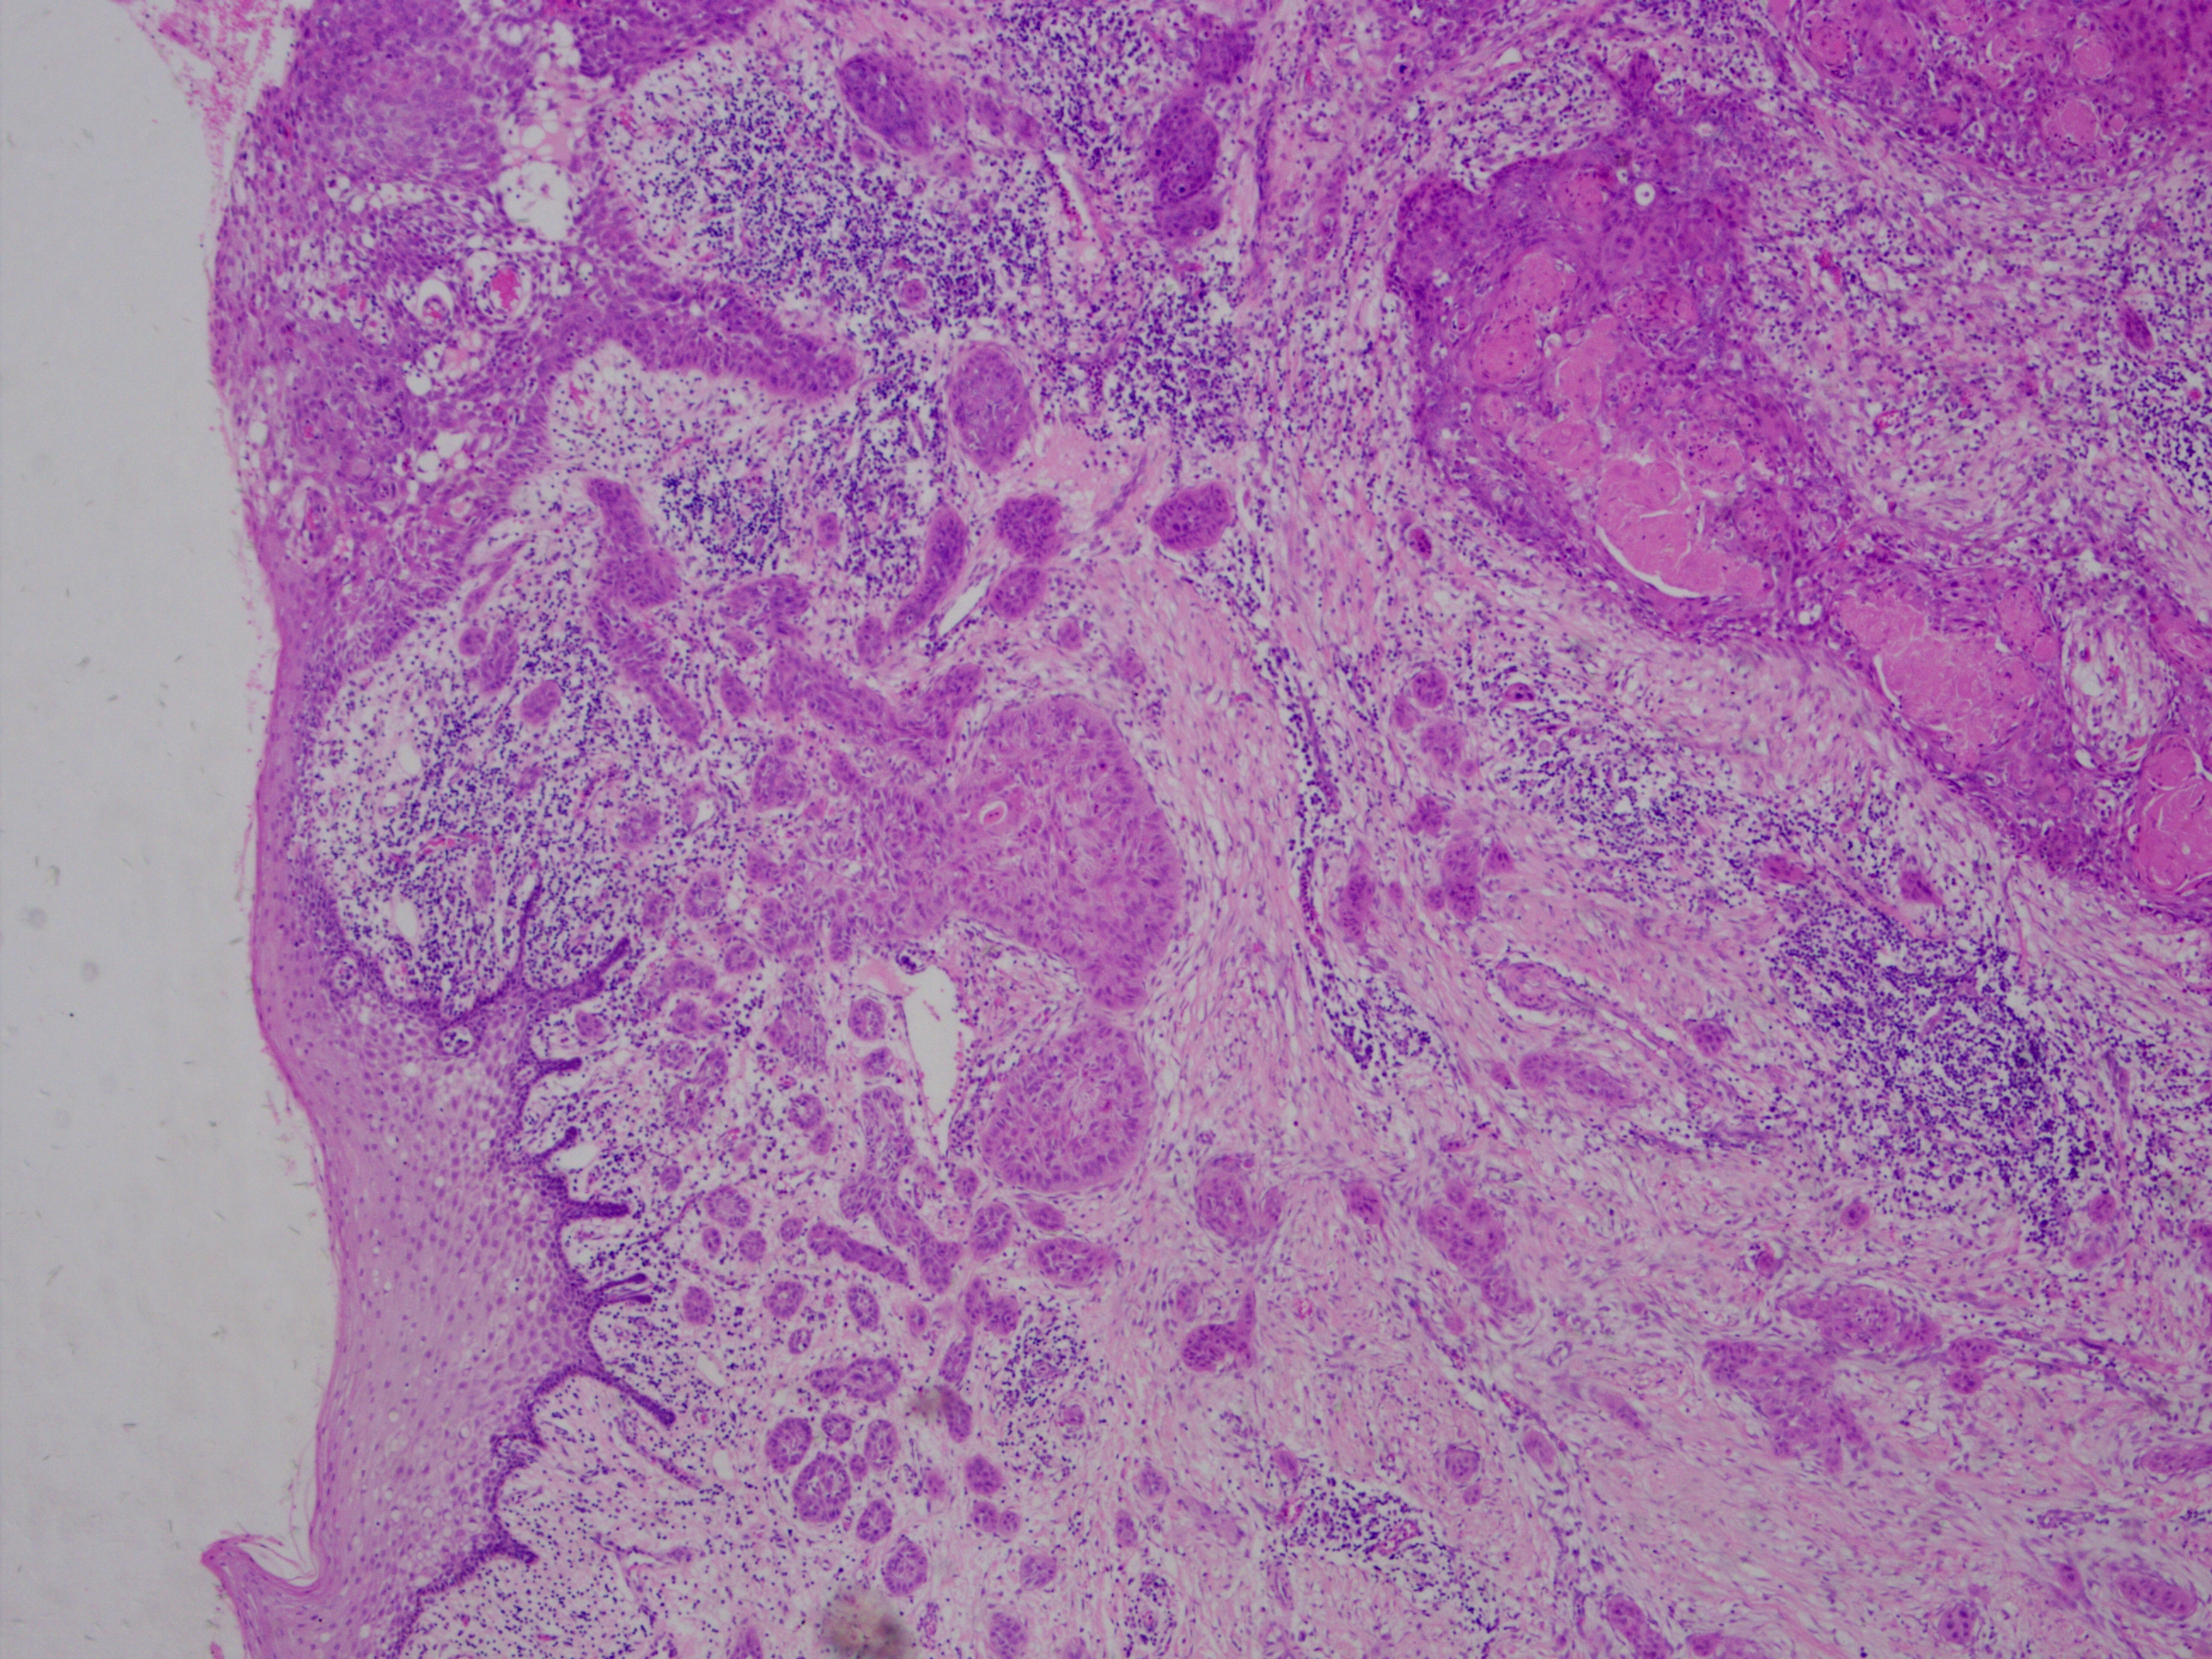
Above: total magnification 40×.
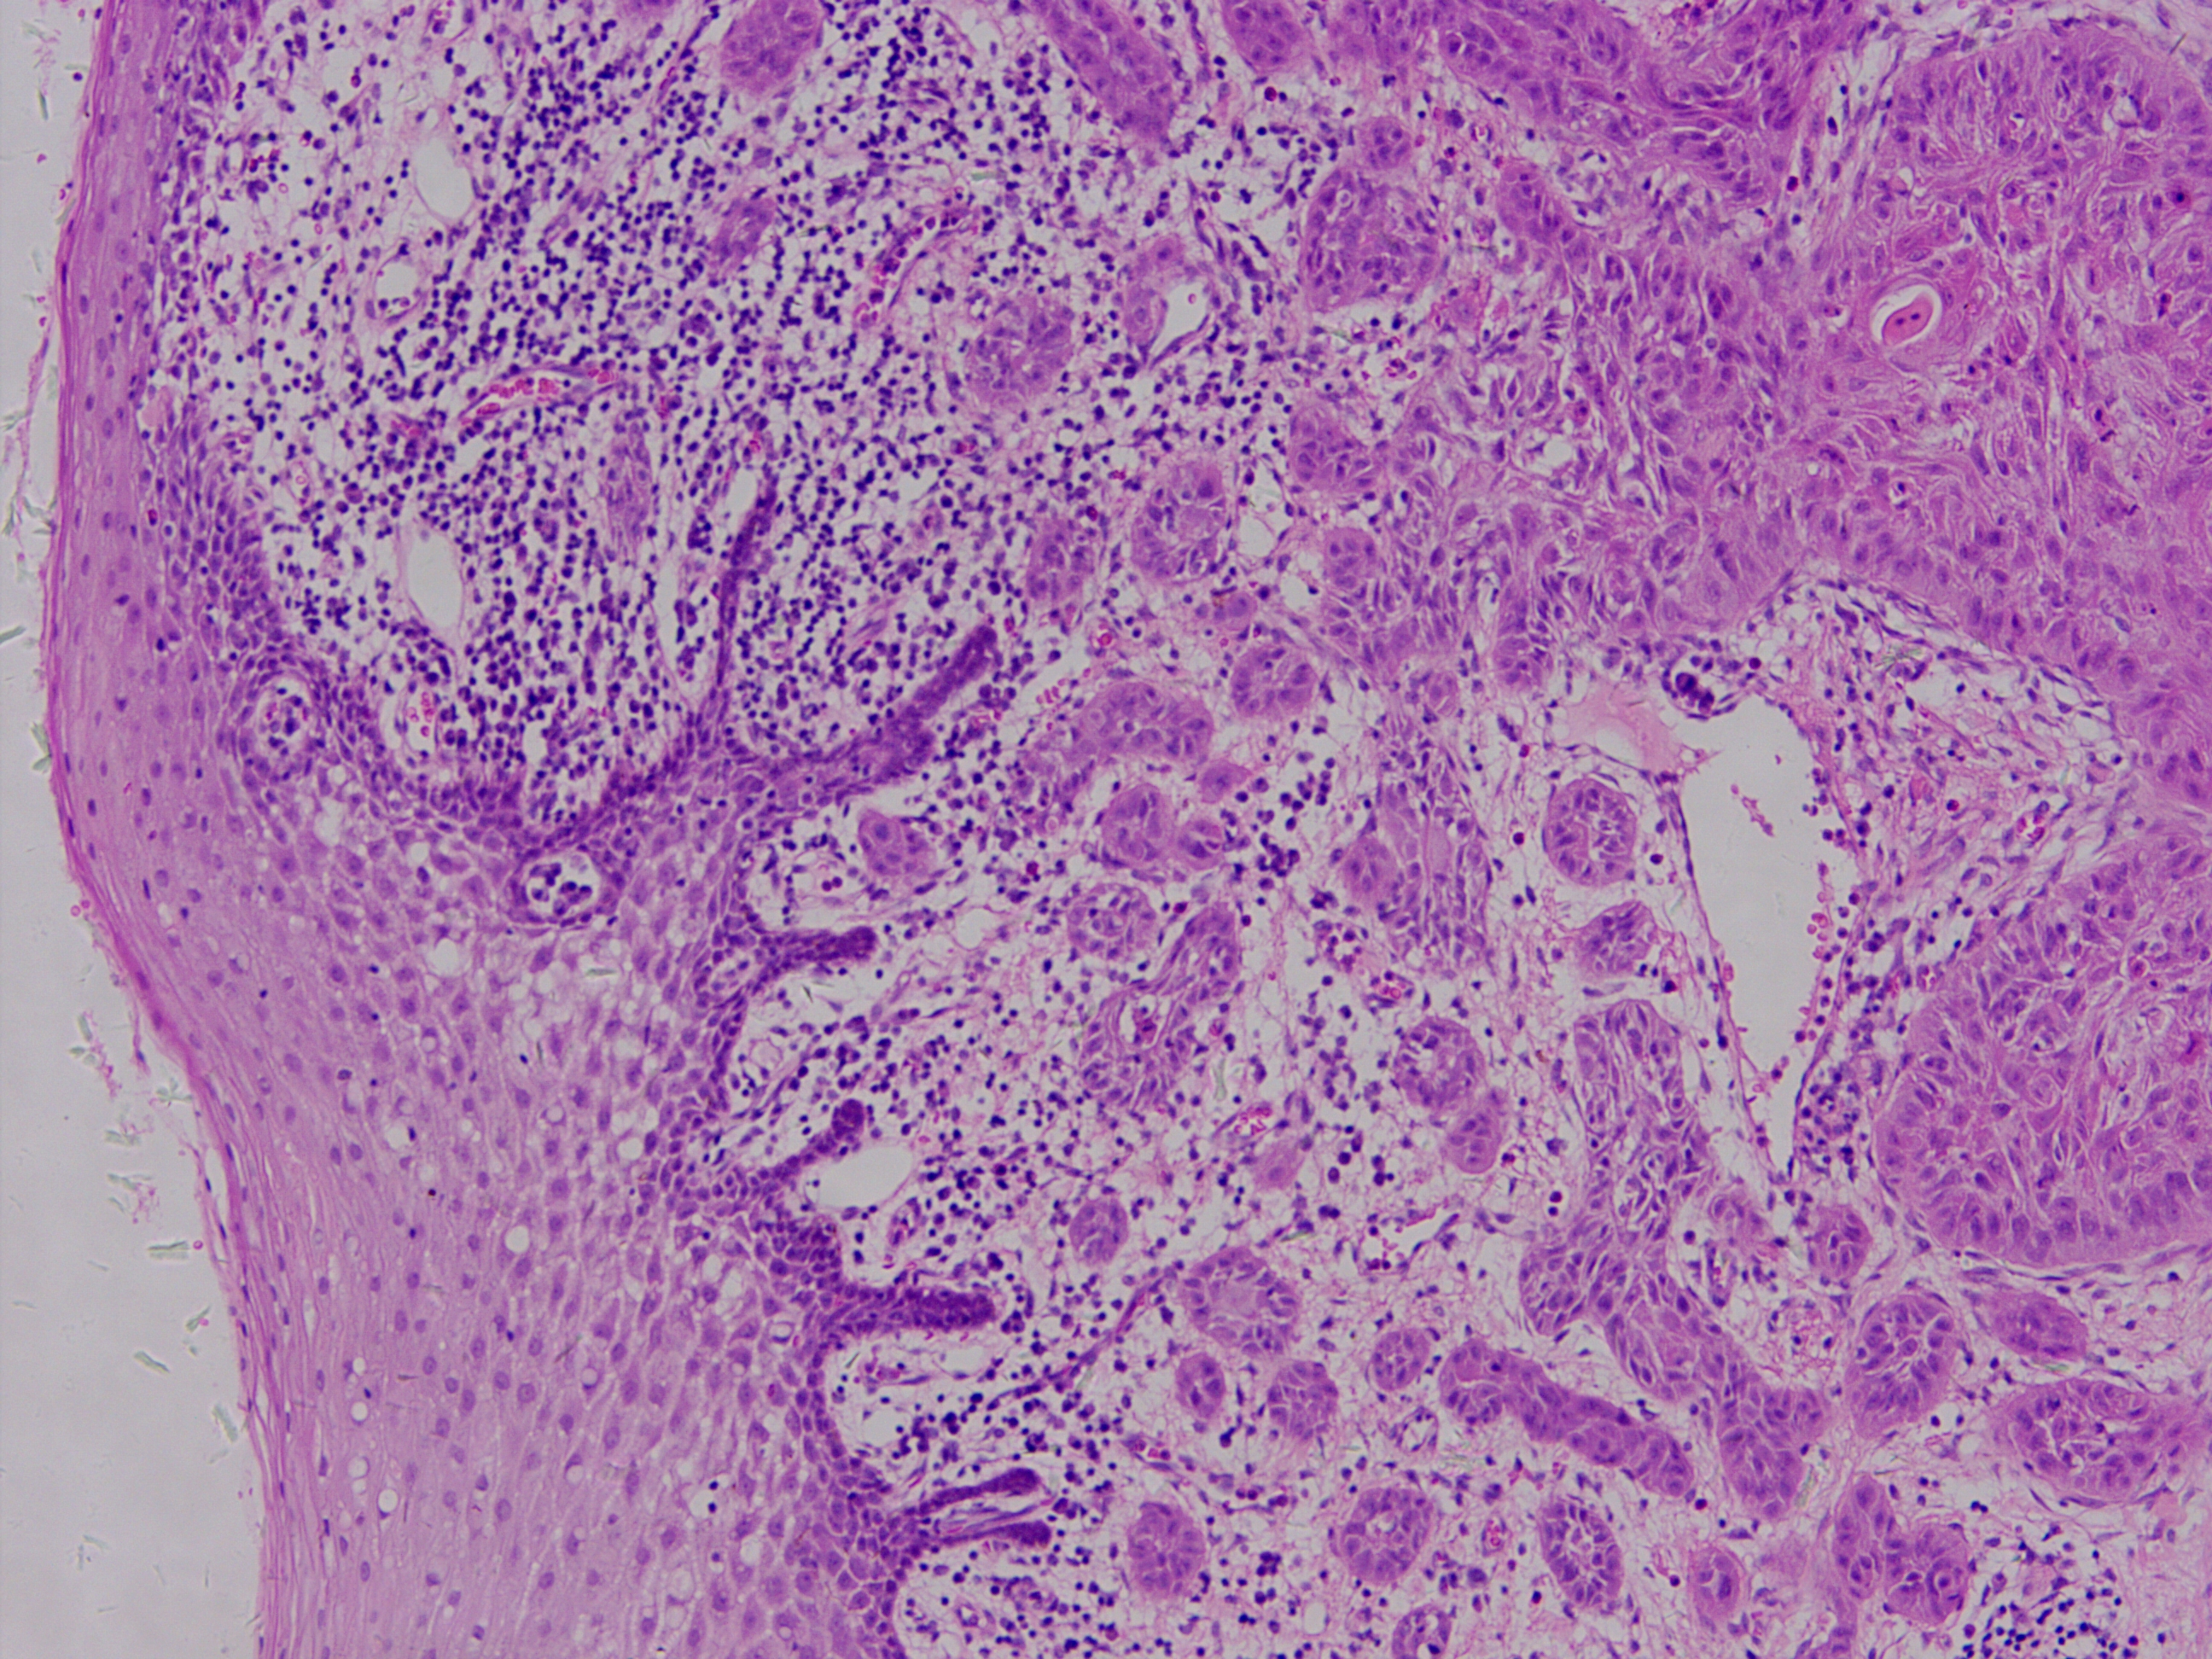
Above: total magnification 100×.
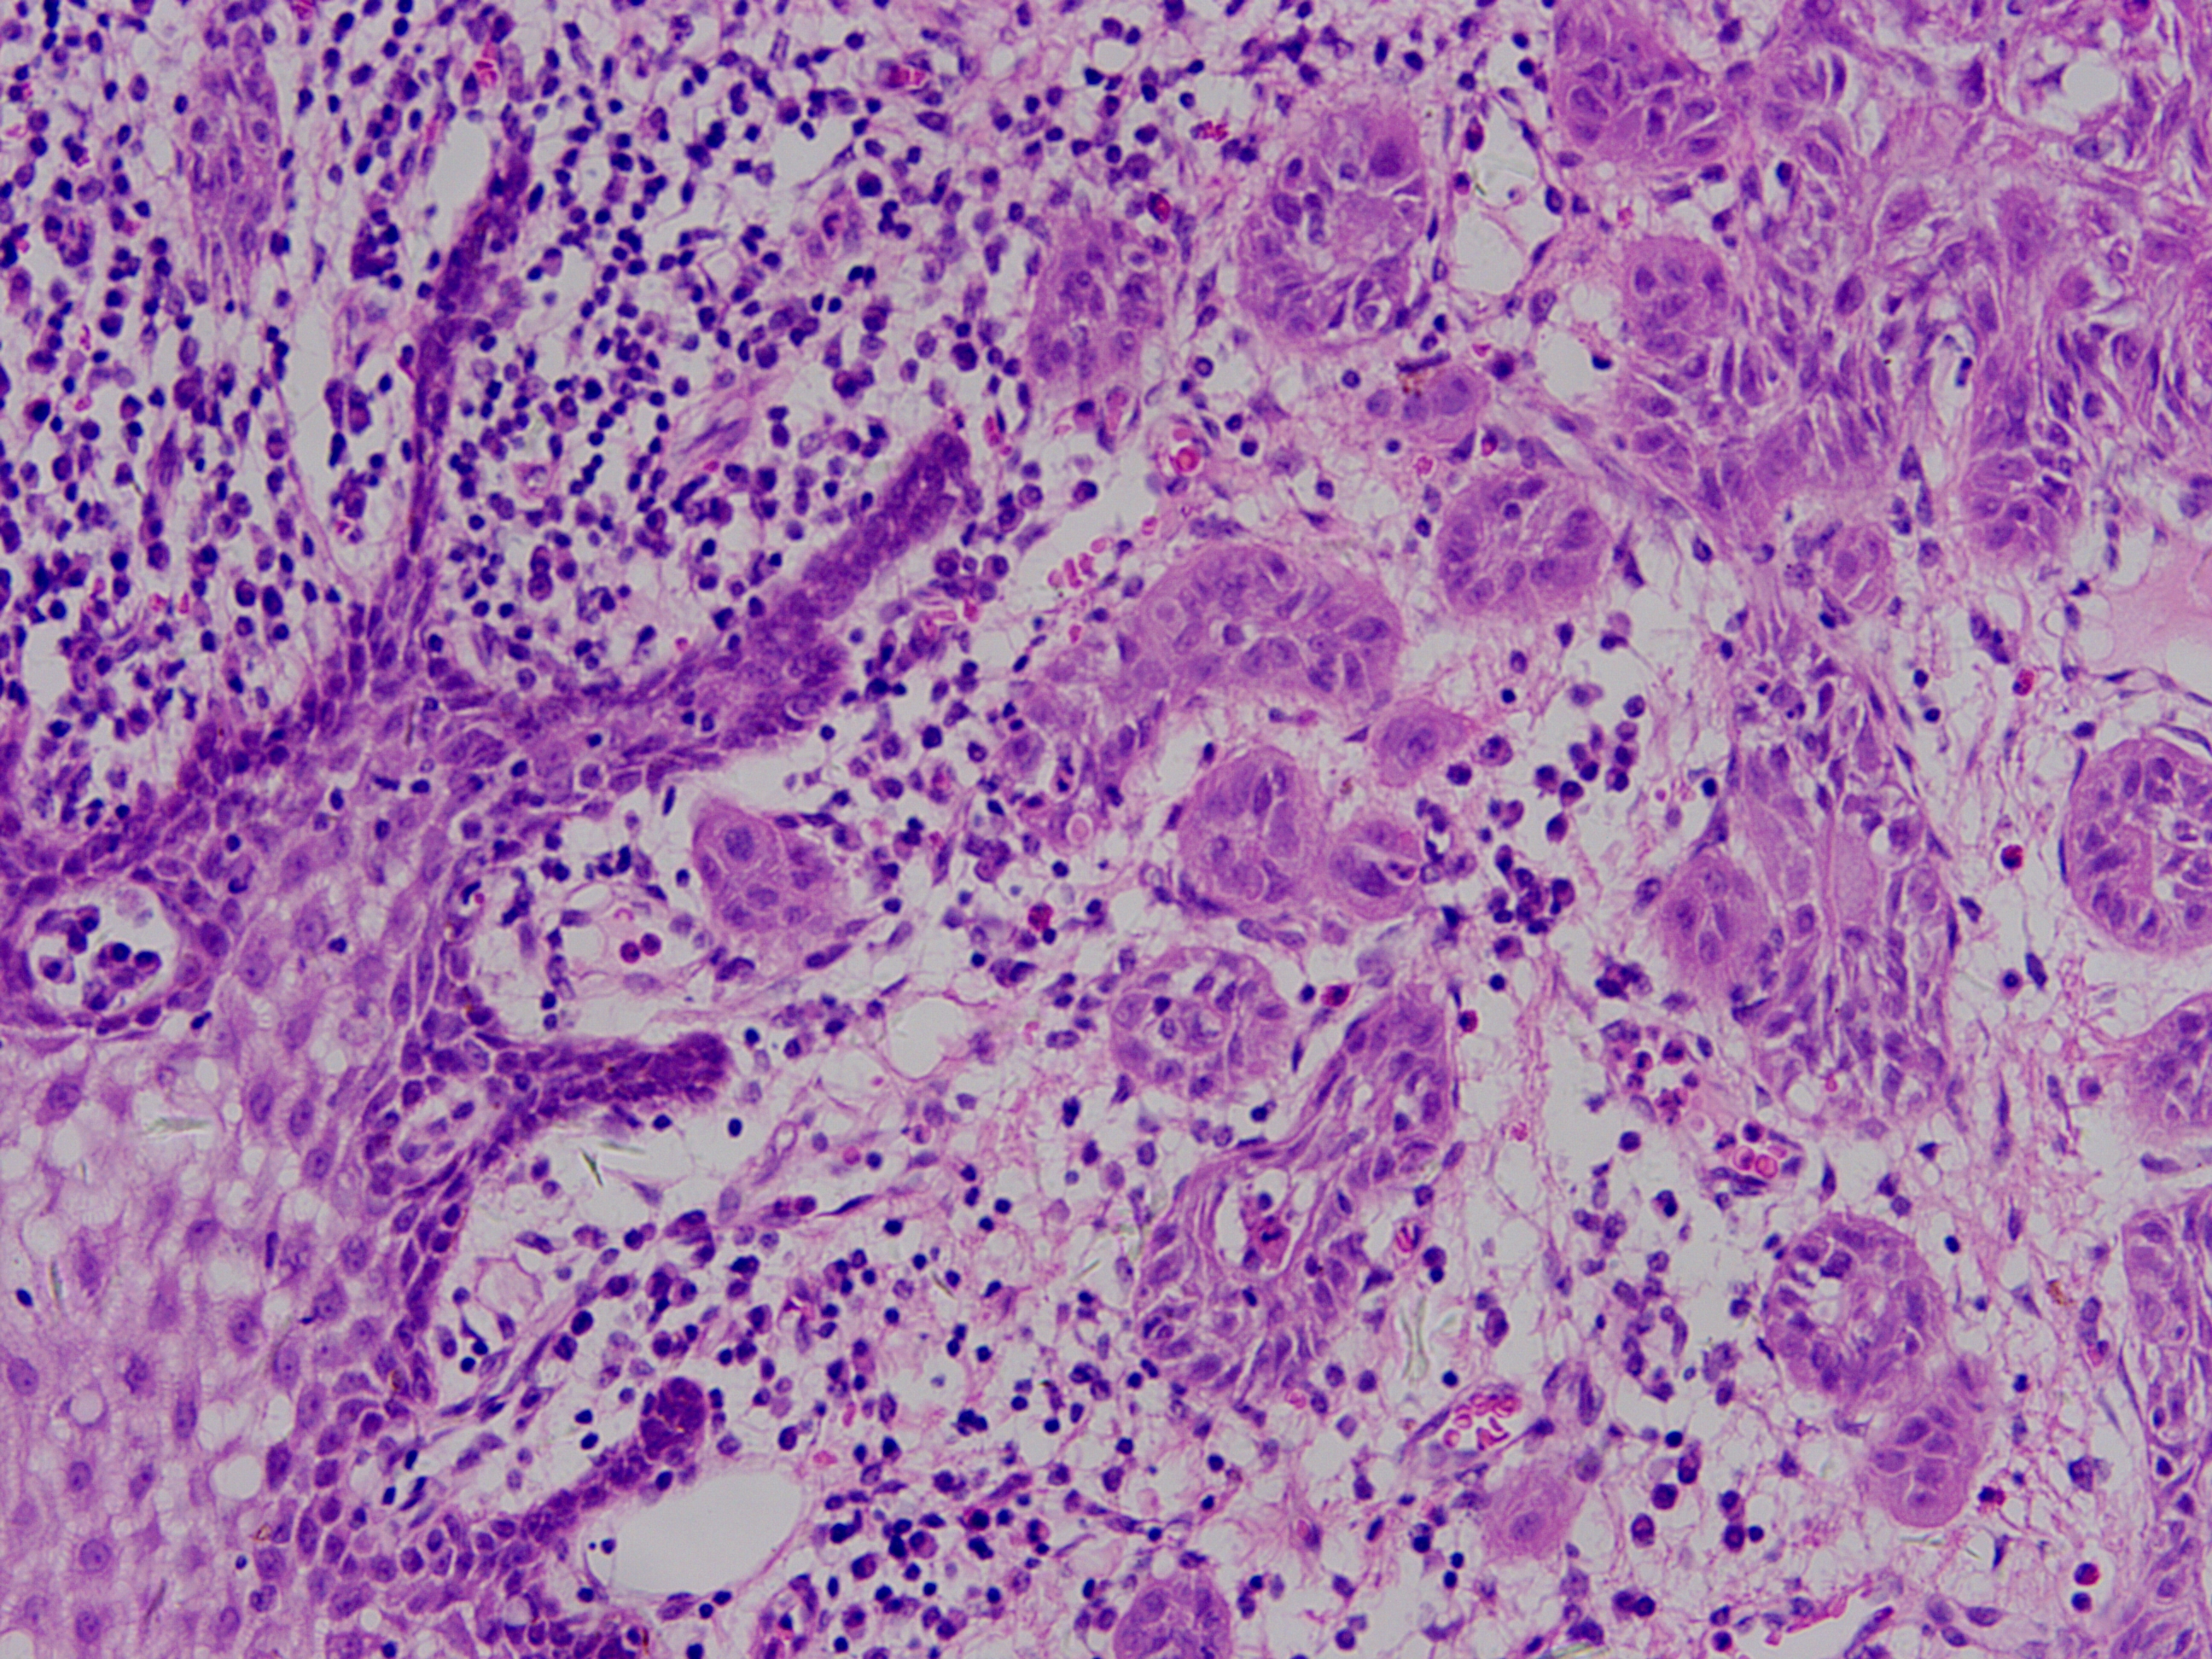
Above: total magnification 200×.
Hematoxylin and eosin section from the tongue, with the tumor photographed through the microscope.
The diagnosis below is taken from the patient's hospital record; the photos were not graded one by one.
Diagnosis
Squamous cell carcinoma, moderately differentiated.